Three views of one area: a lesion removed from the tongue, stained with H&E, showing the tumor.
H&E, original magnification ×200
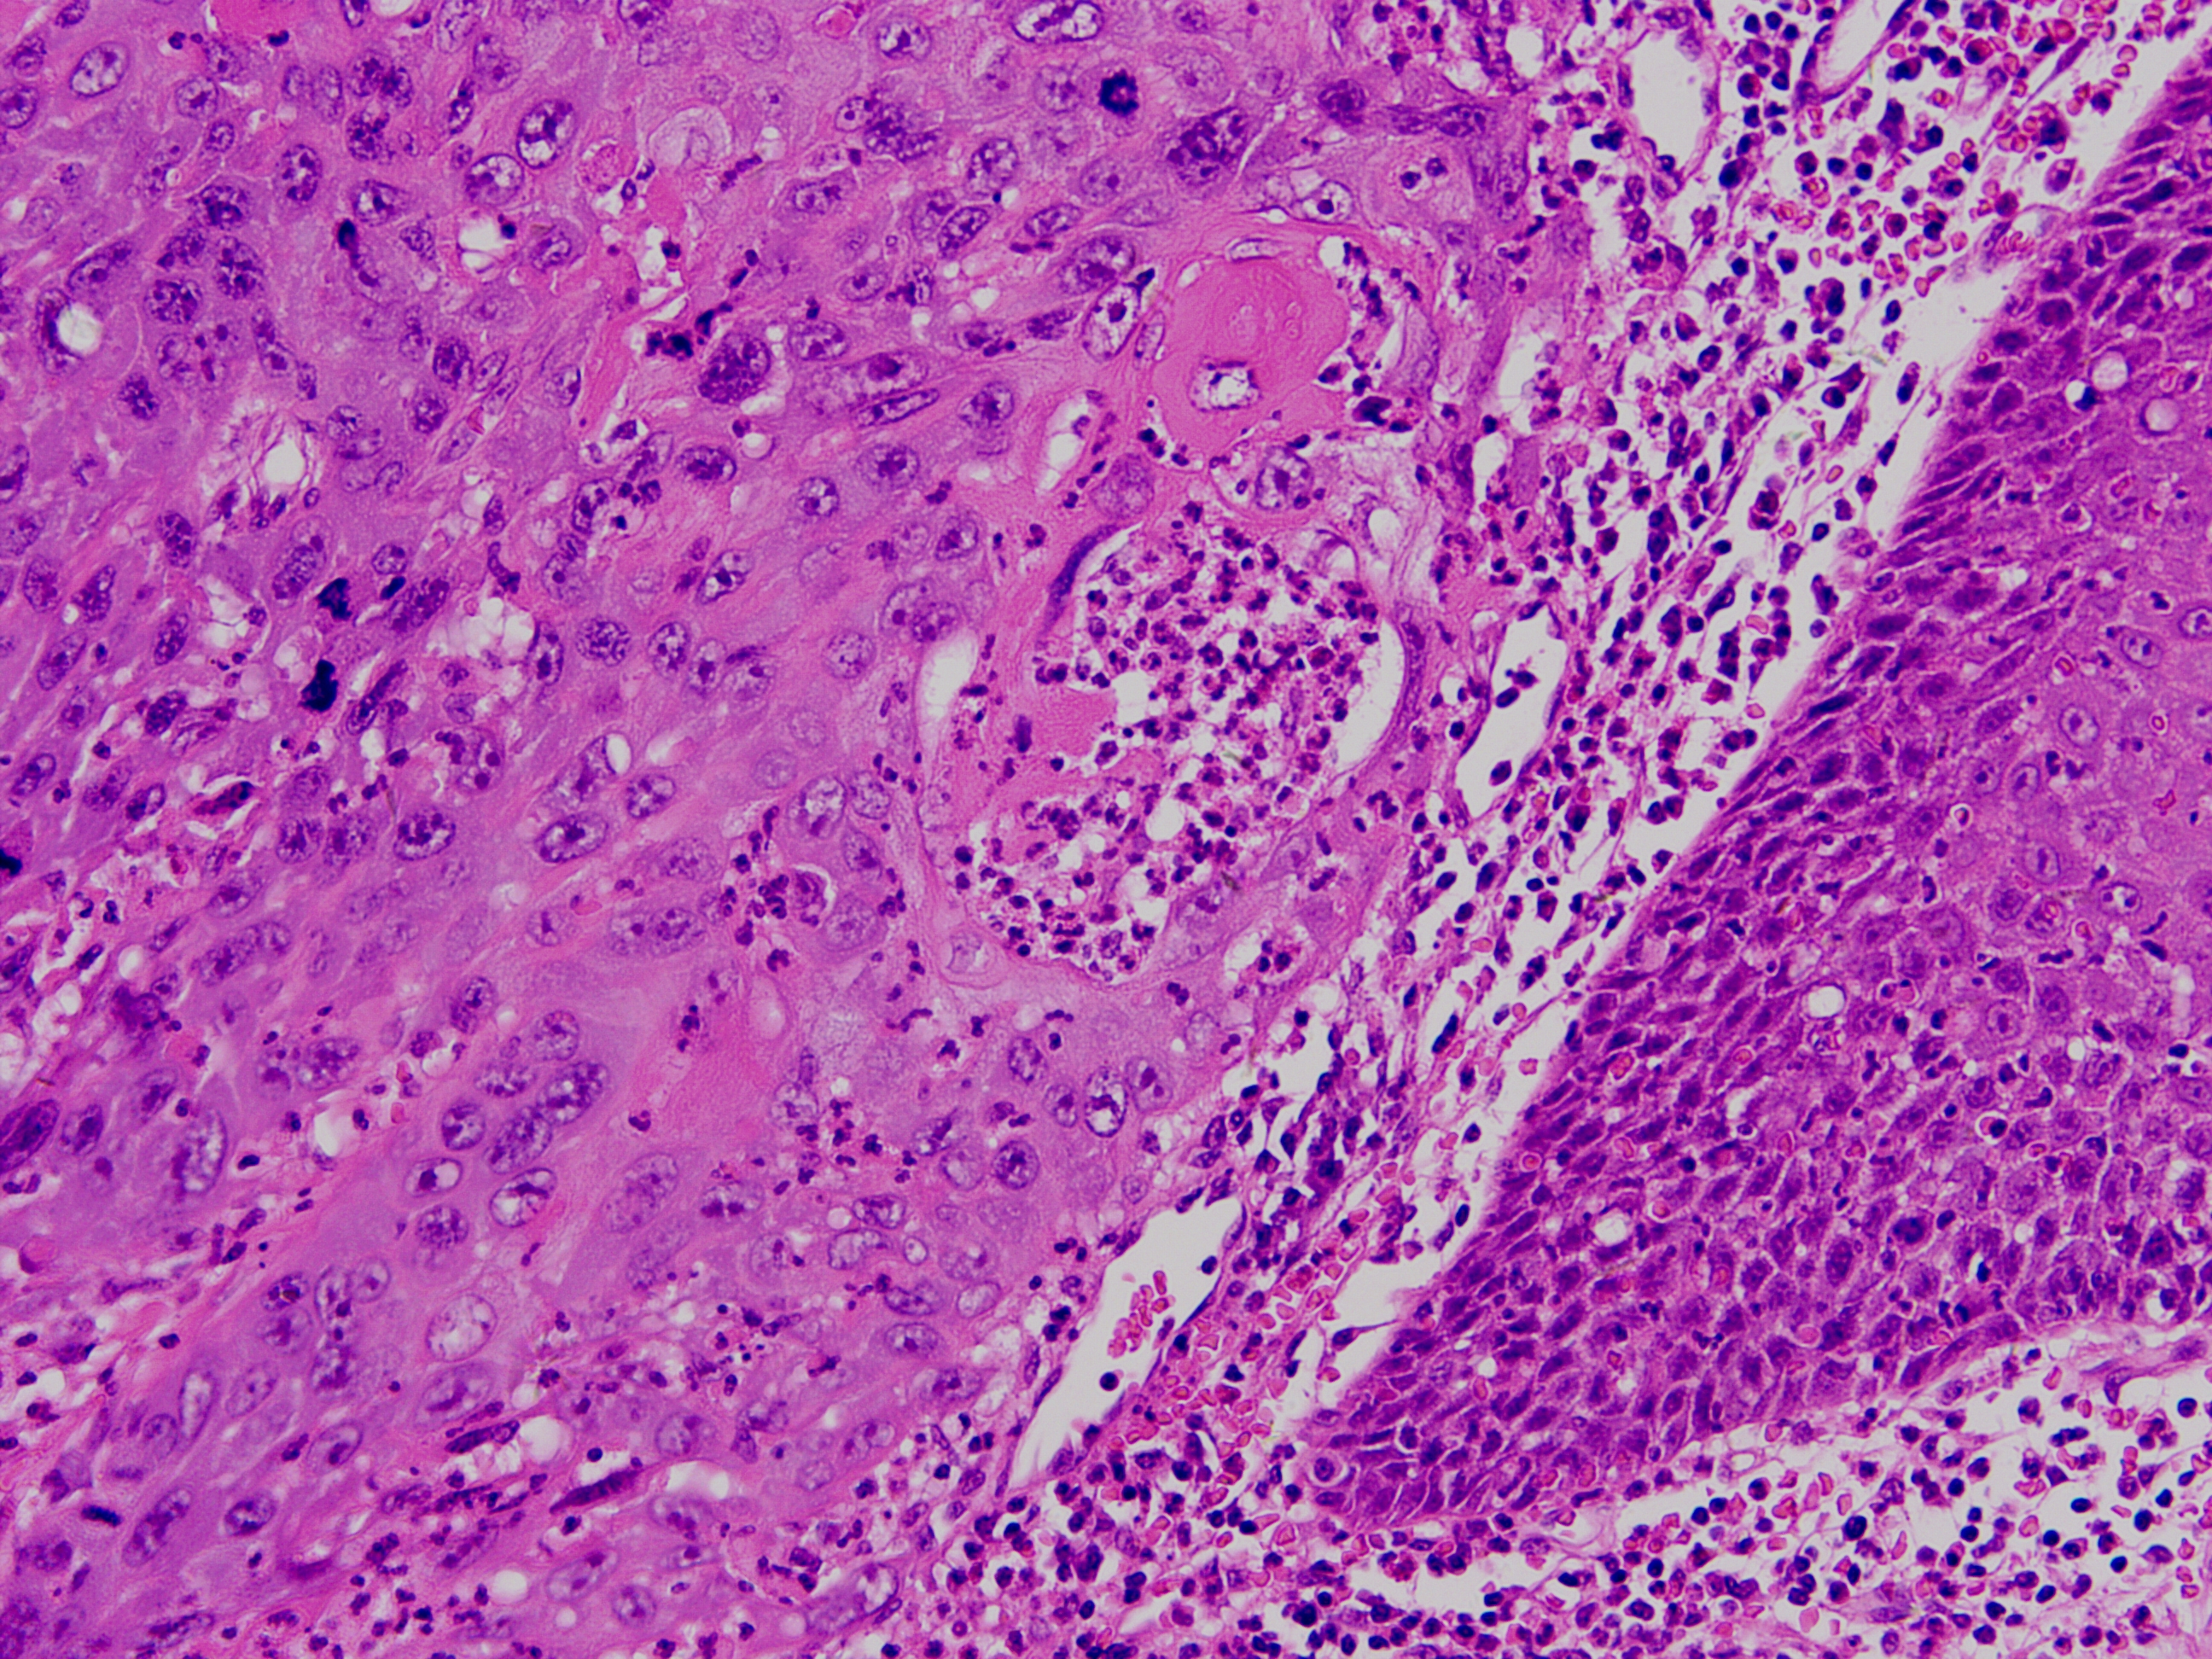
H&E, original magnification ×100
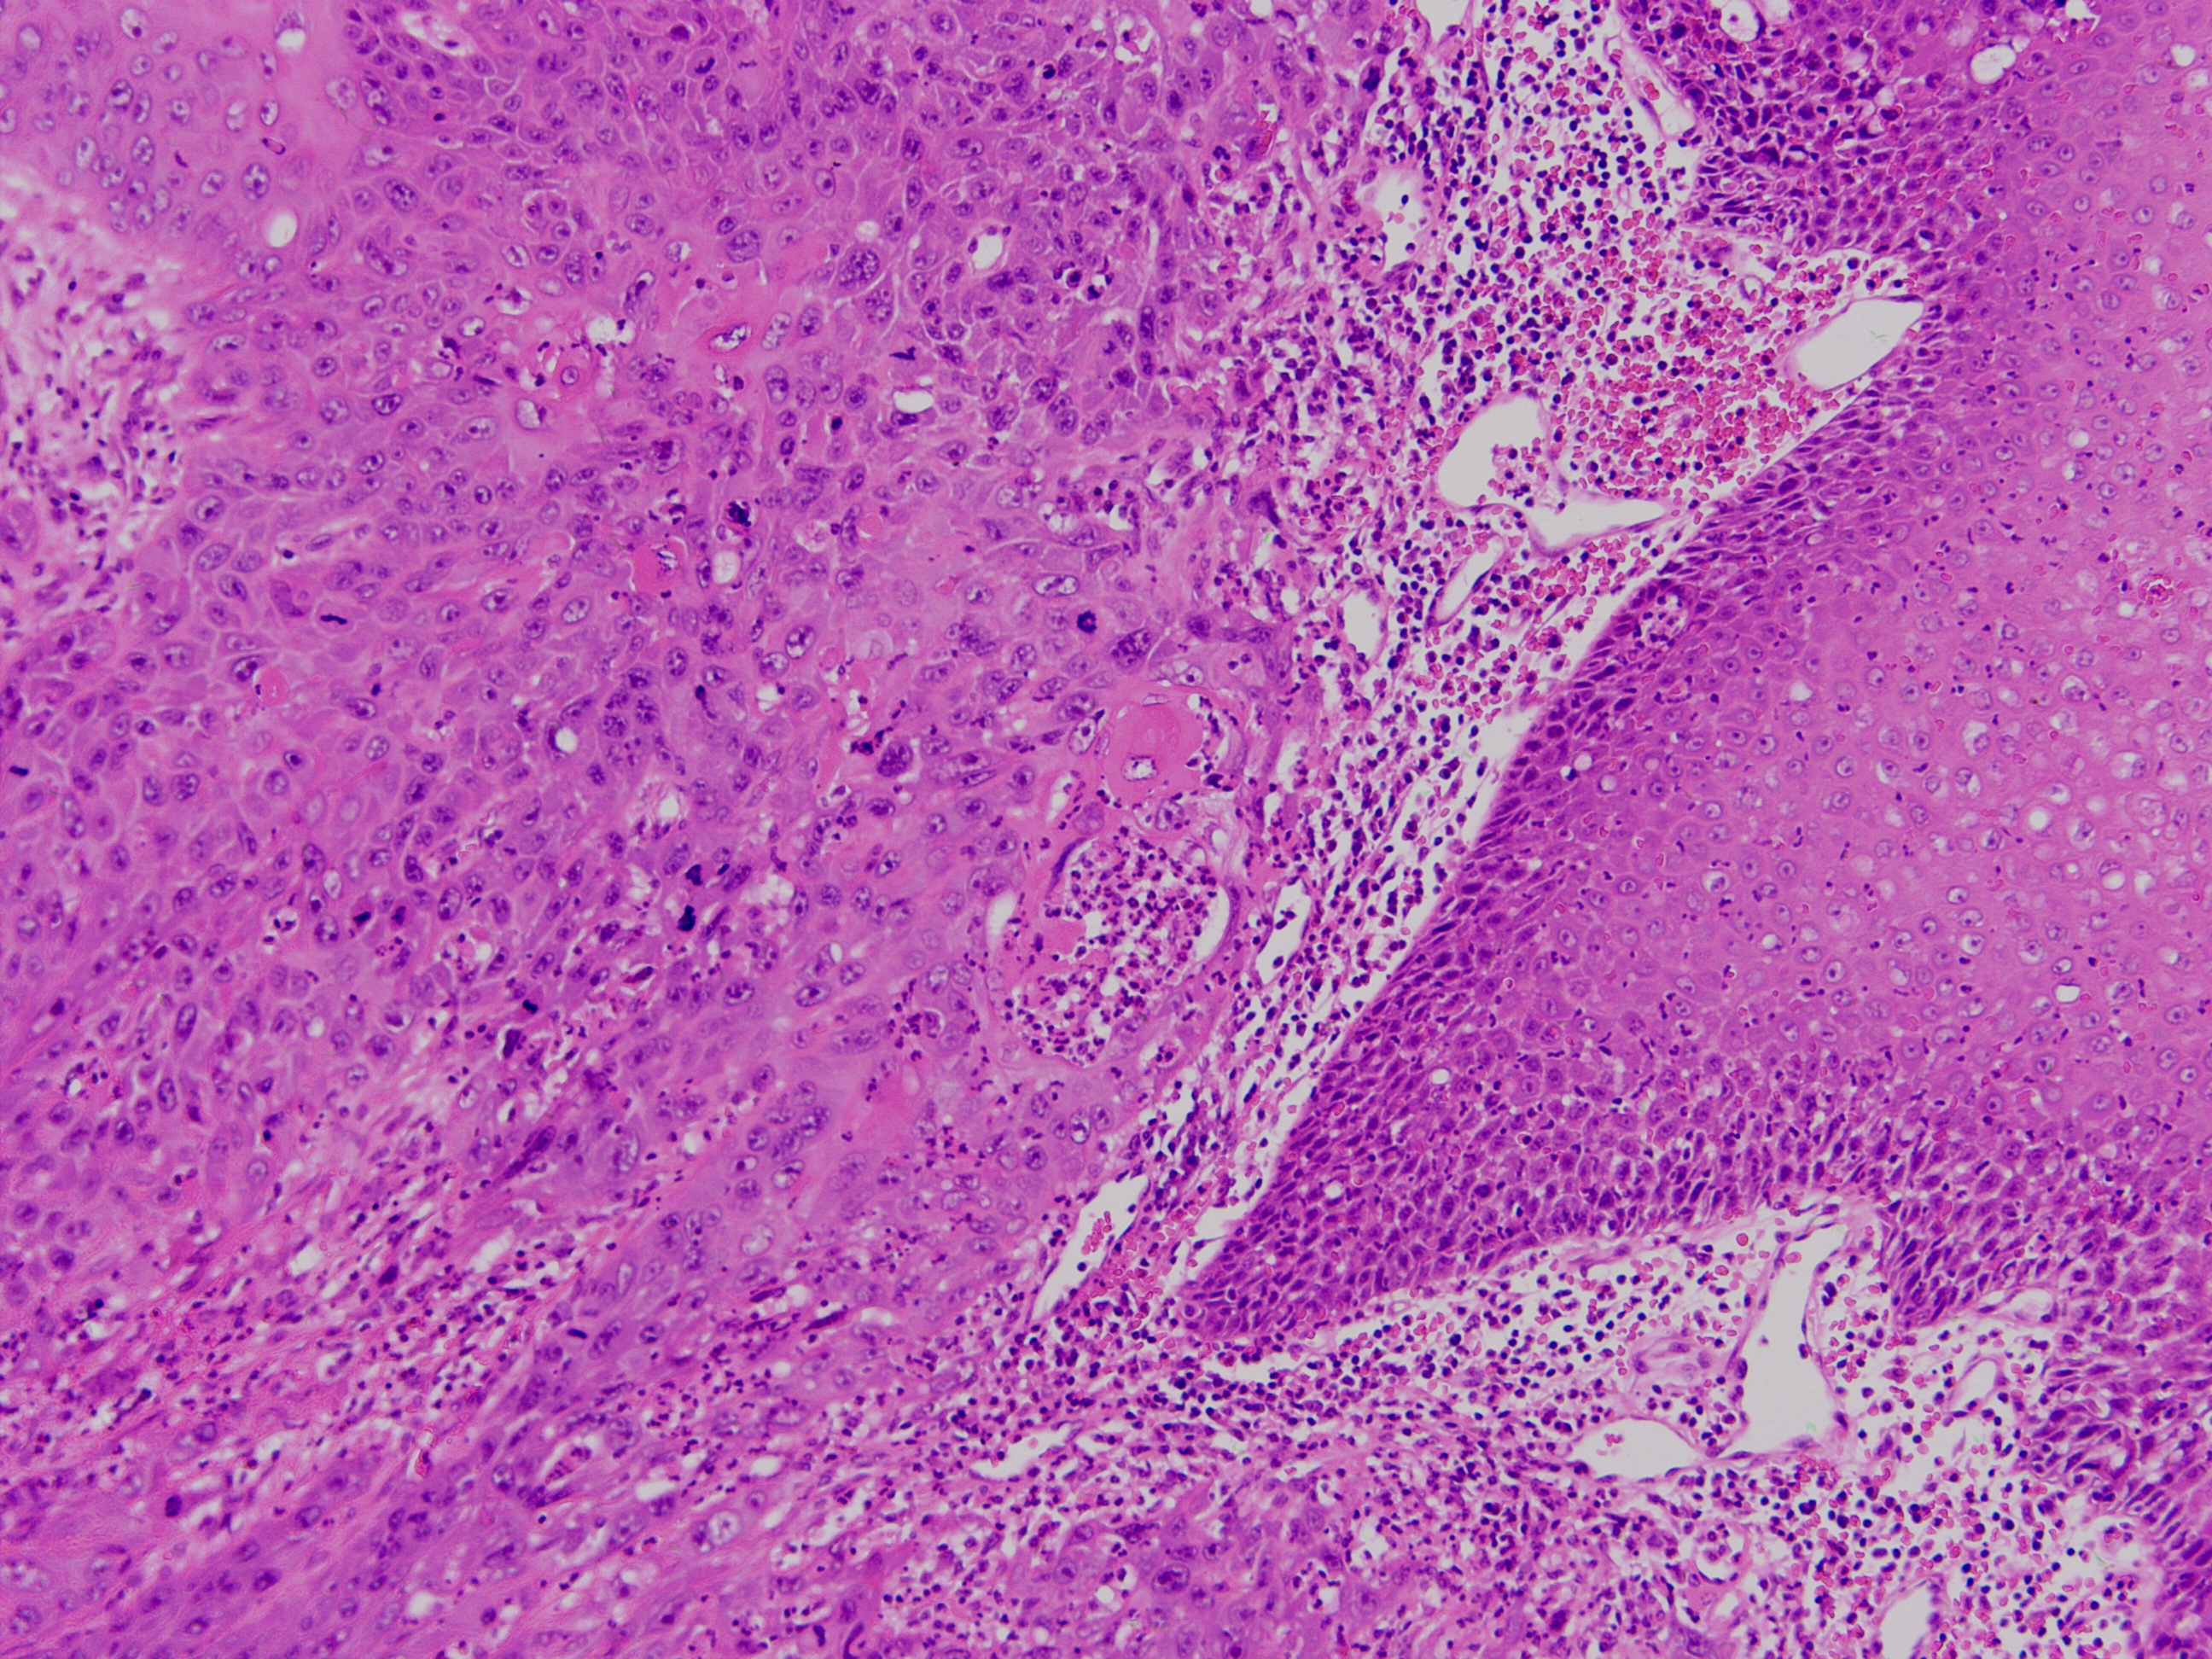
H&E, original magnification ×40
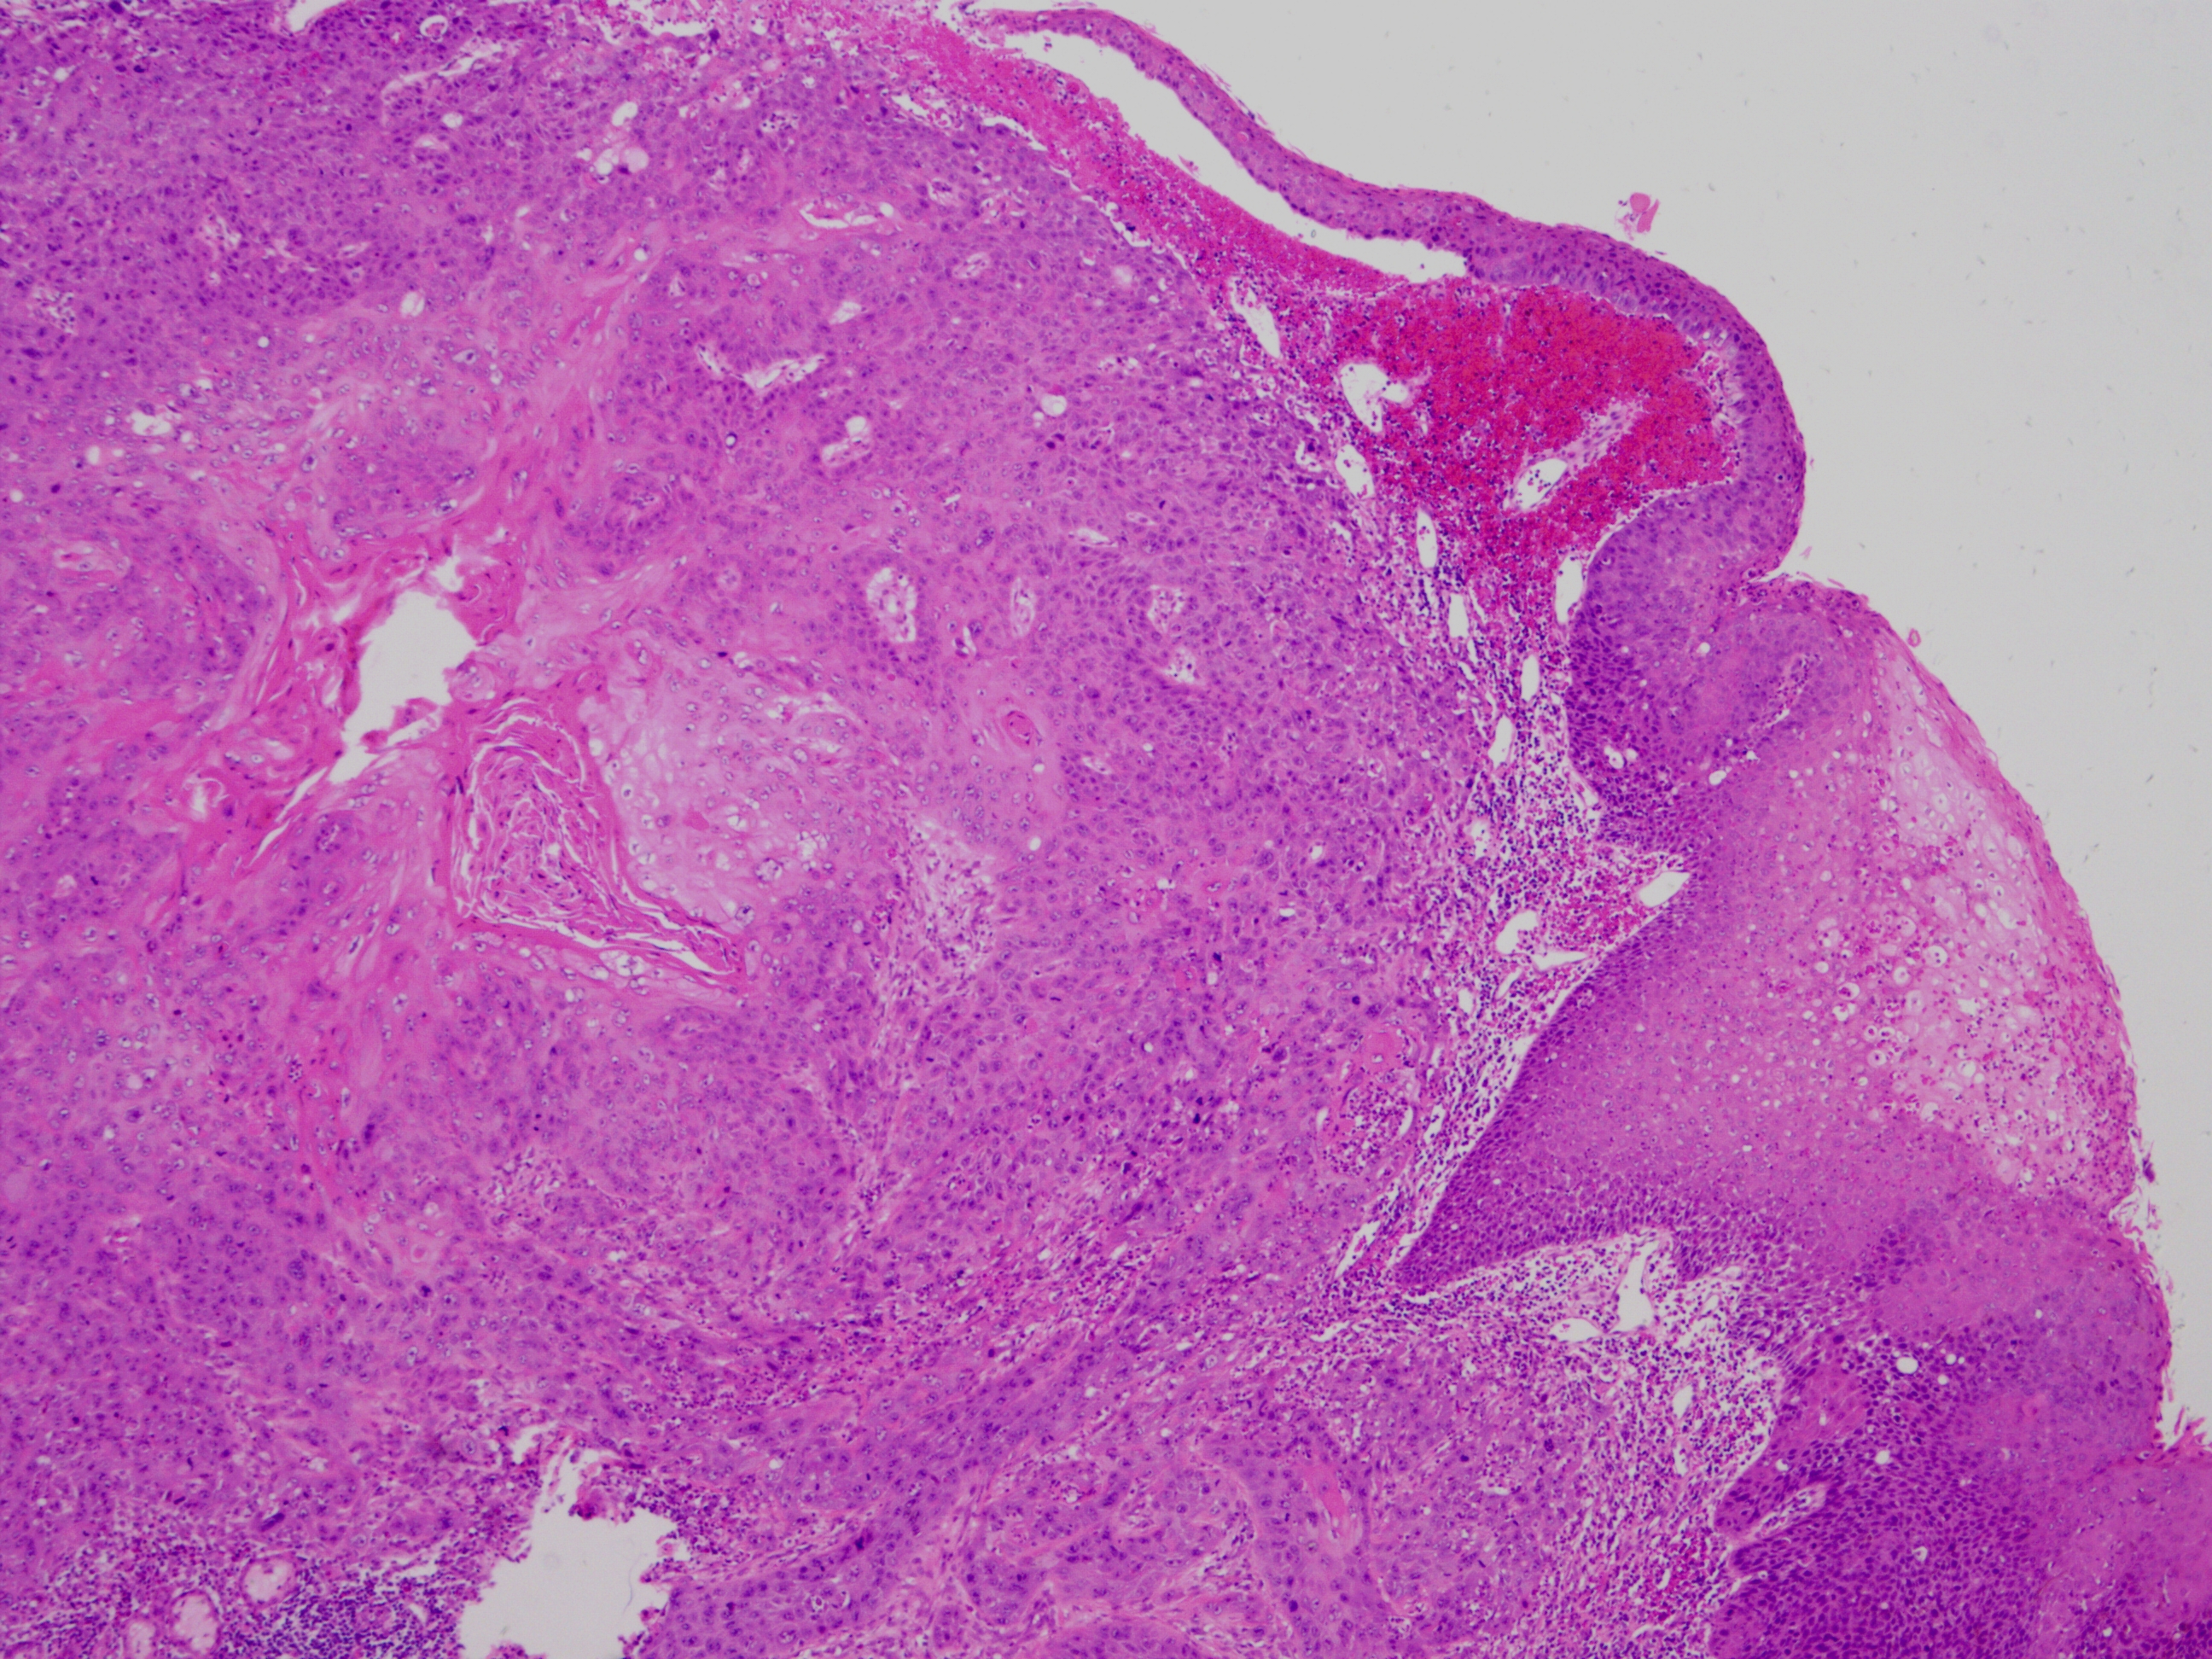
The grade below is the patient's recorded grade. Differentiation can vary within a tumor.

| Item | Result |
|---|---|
| Diagnosis | oral squamous cell carcinoma |
| Differentiation | moderately differentiated |